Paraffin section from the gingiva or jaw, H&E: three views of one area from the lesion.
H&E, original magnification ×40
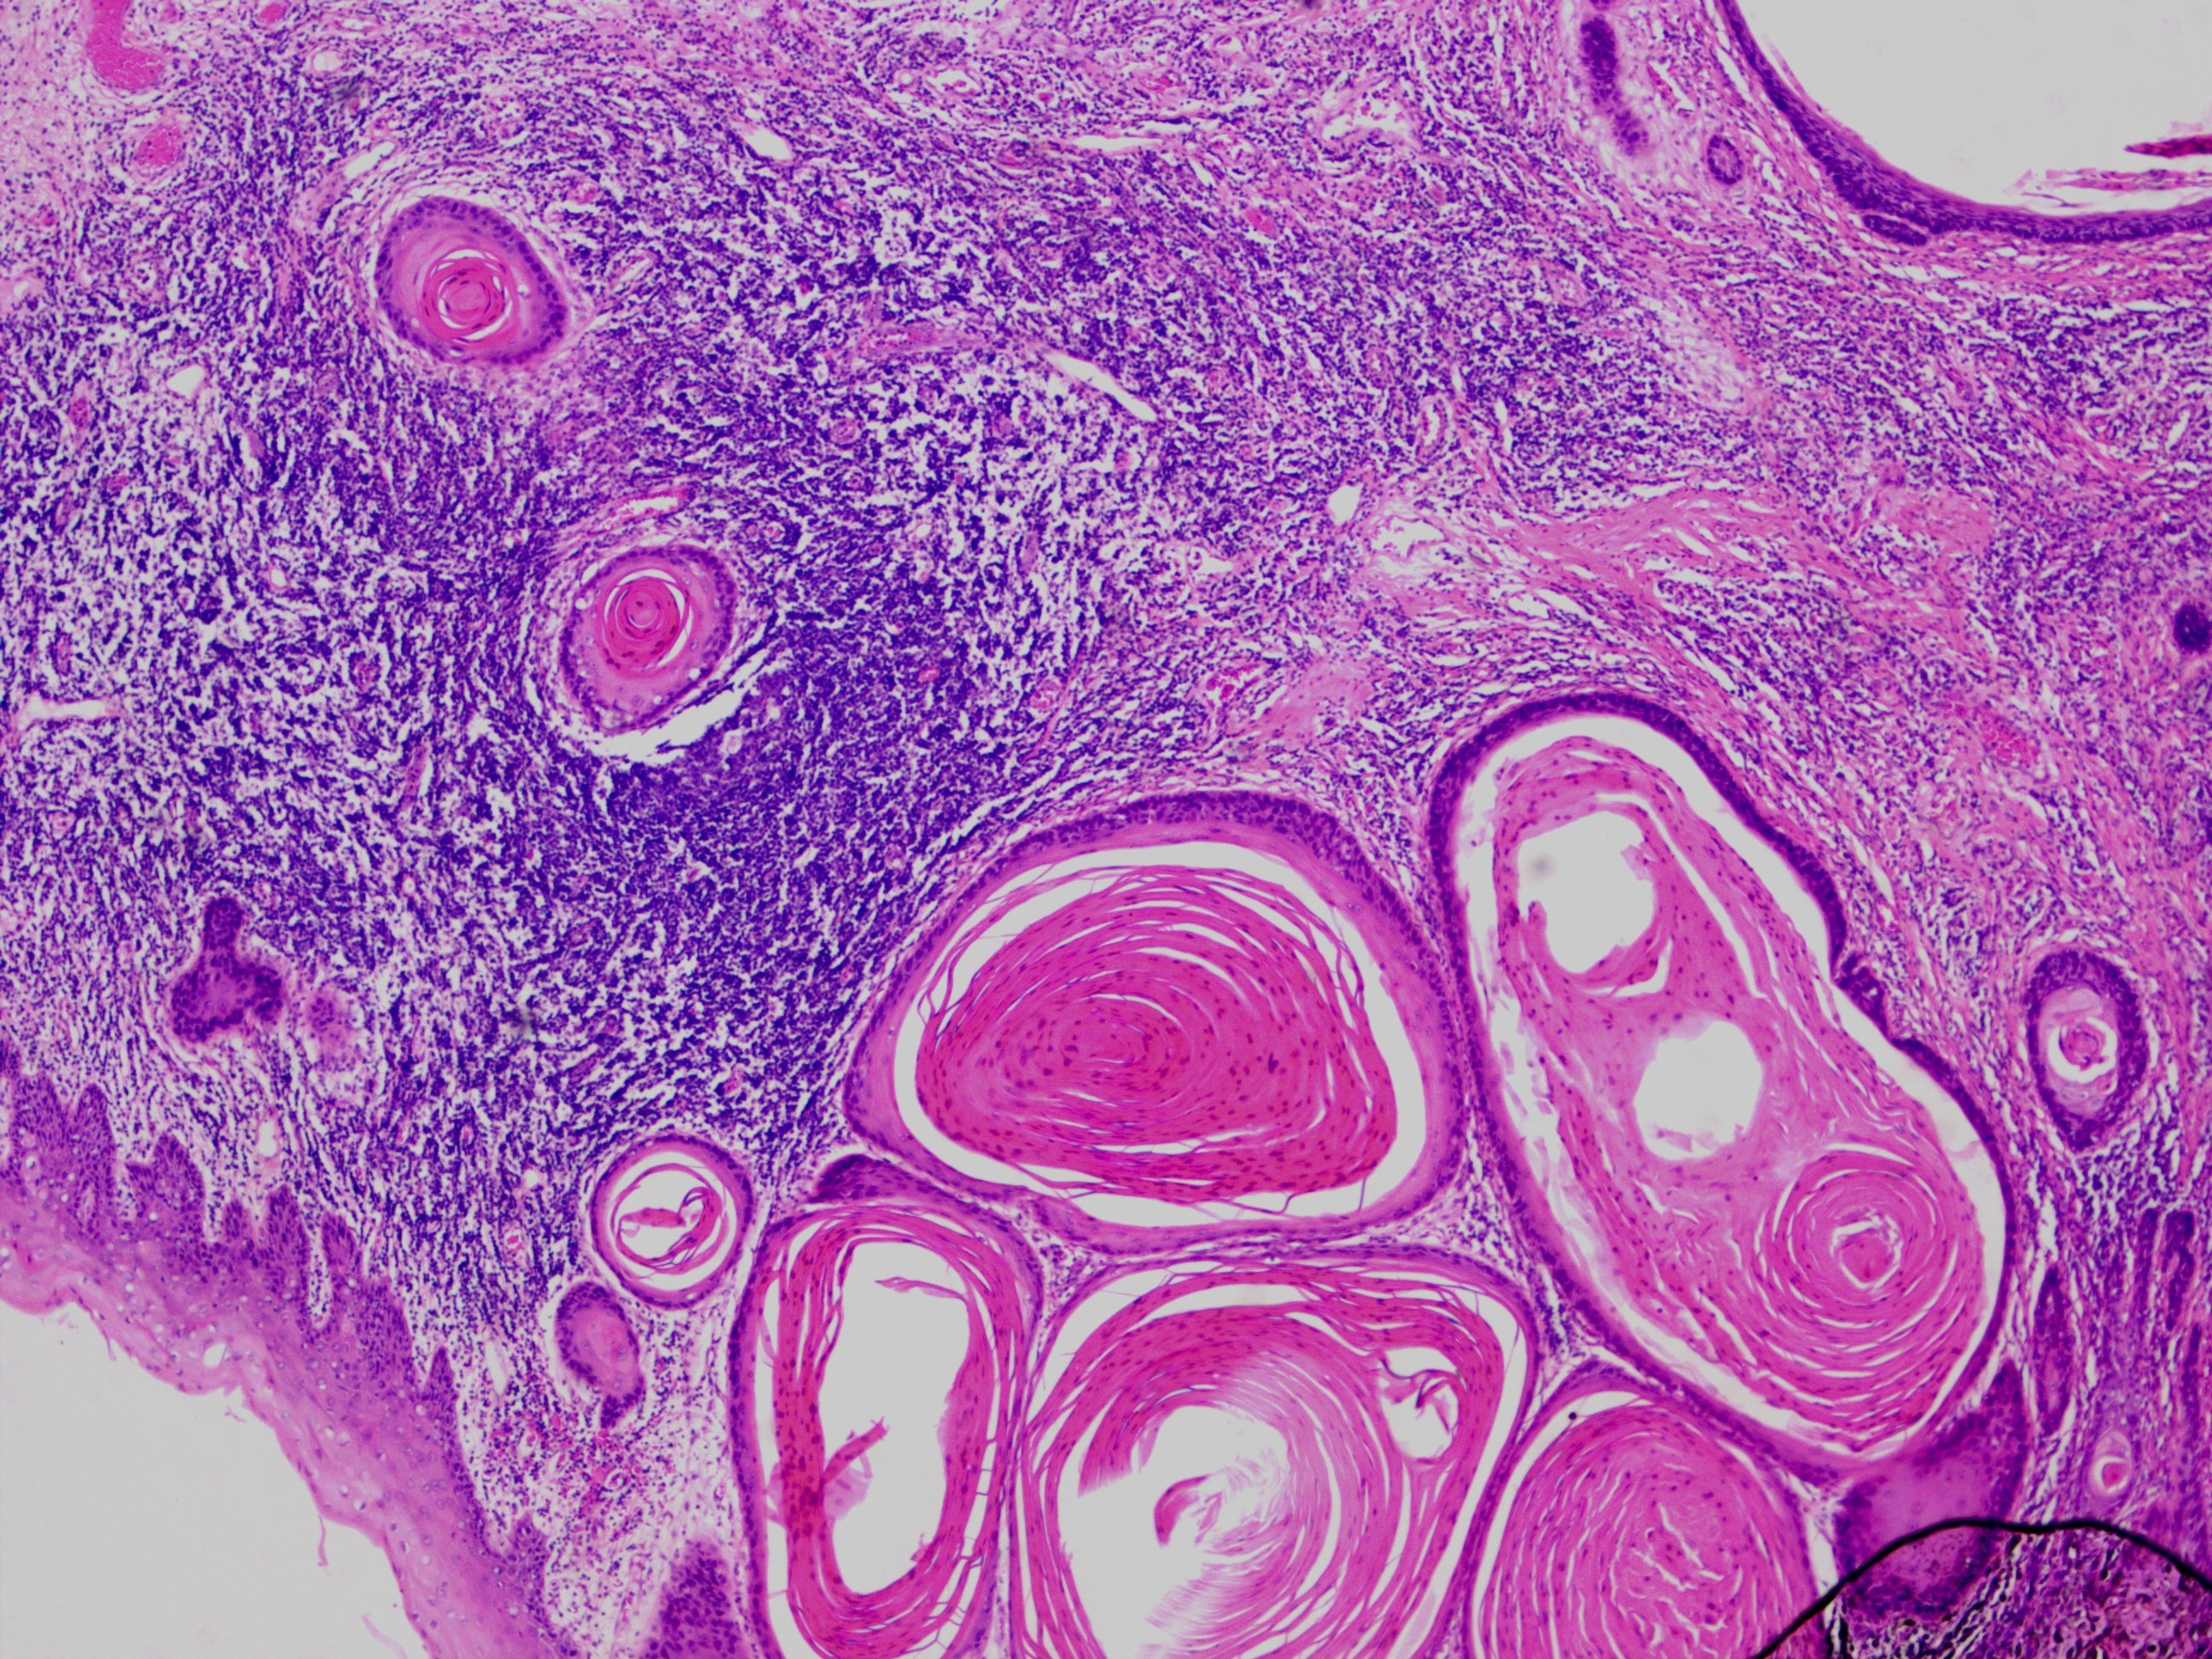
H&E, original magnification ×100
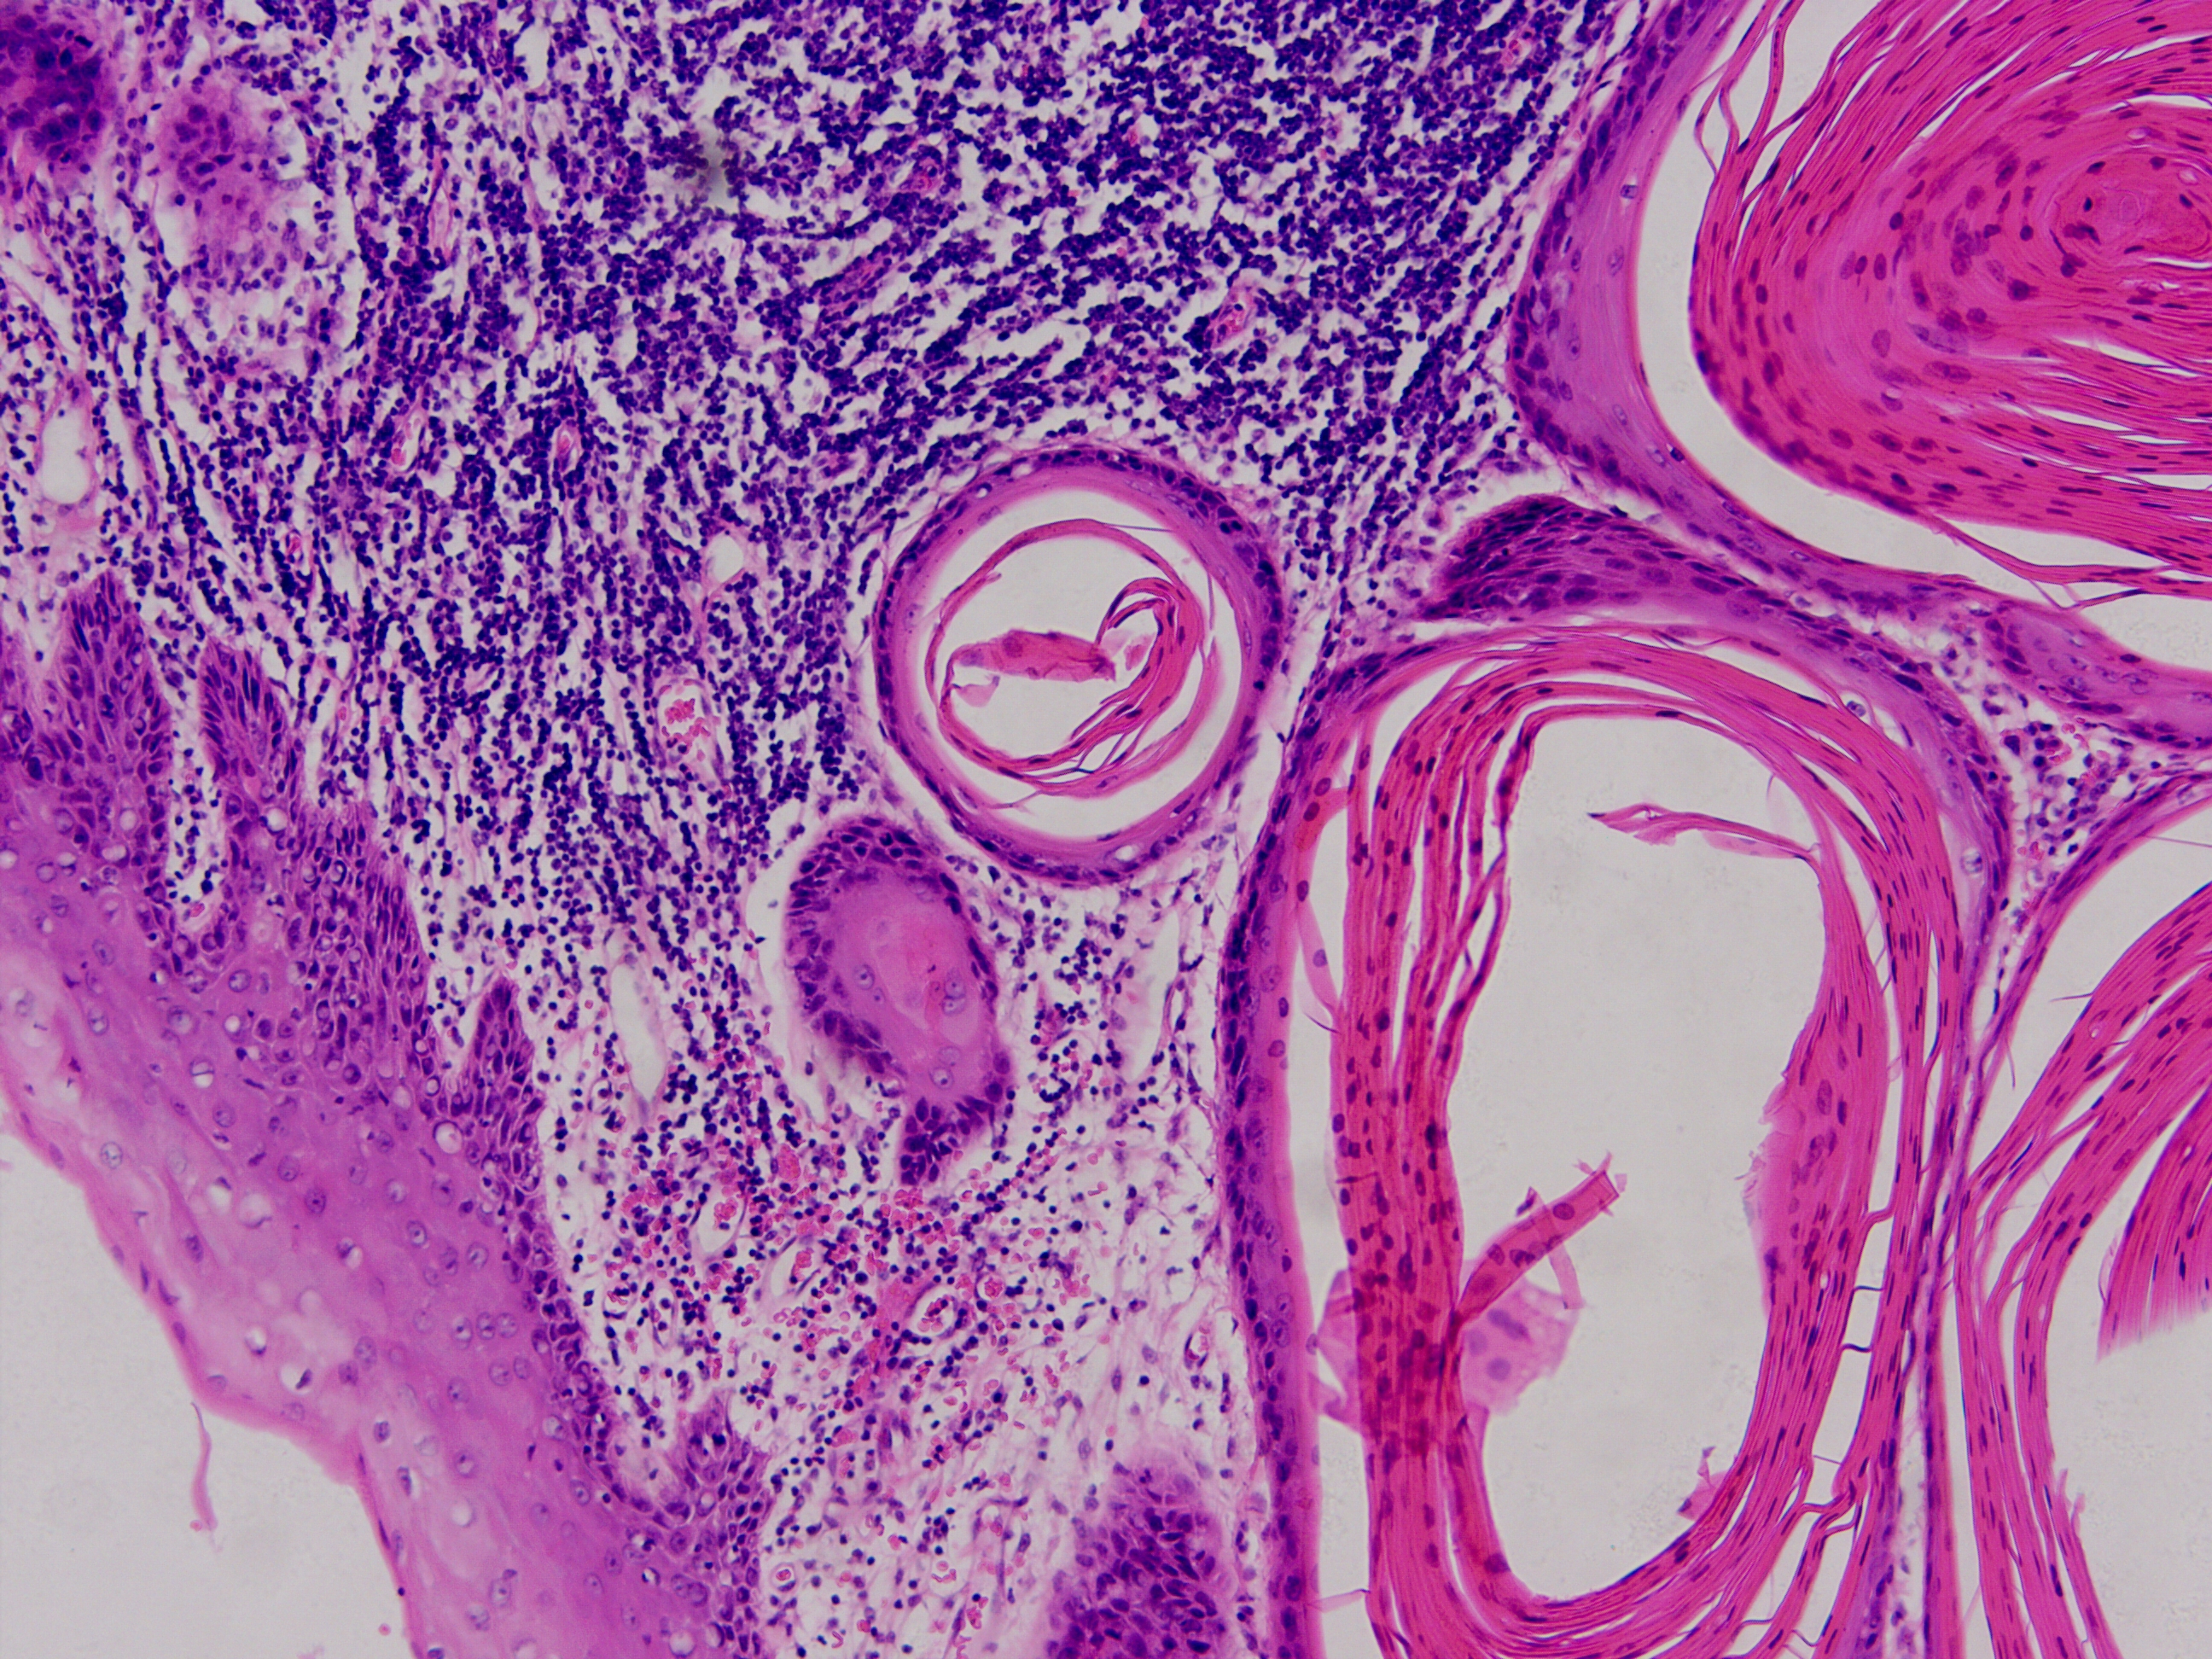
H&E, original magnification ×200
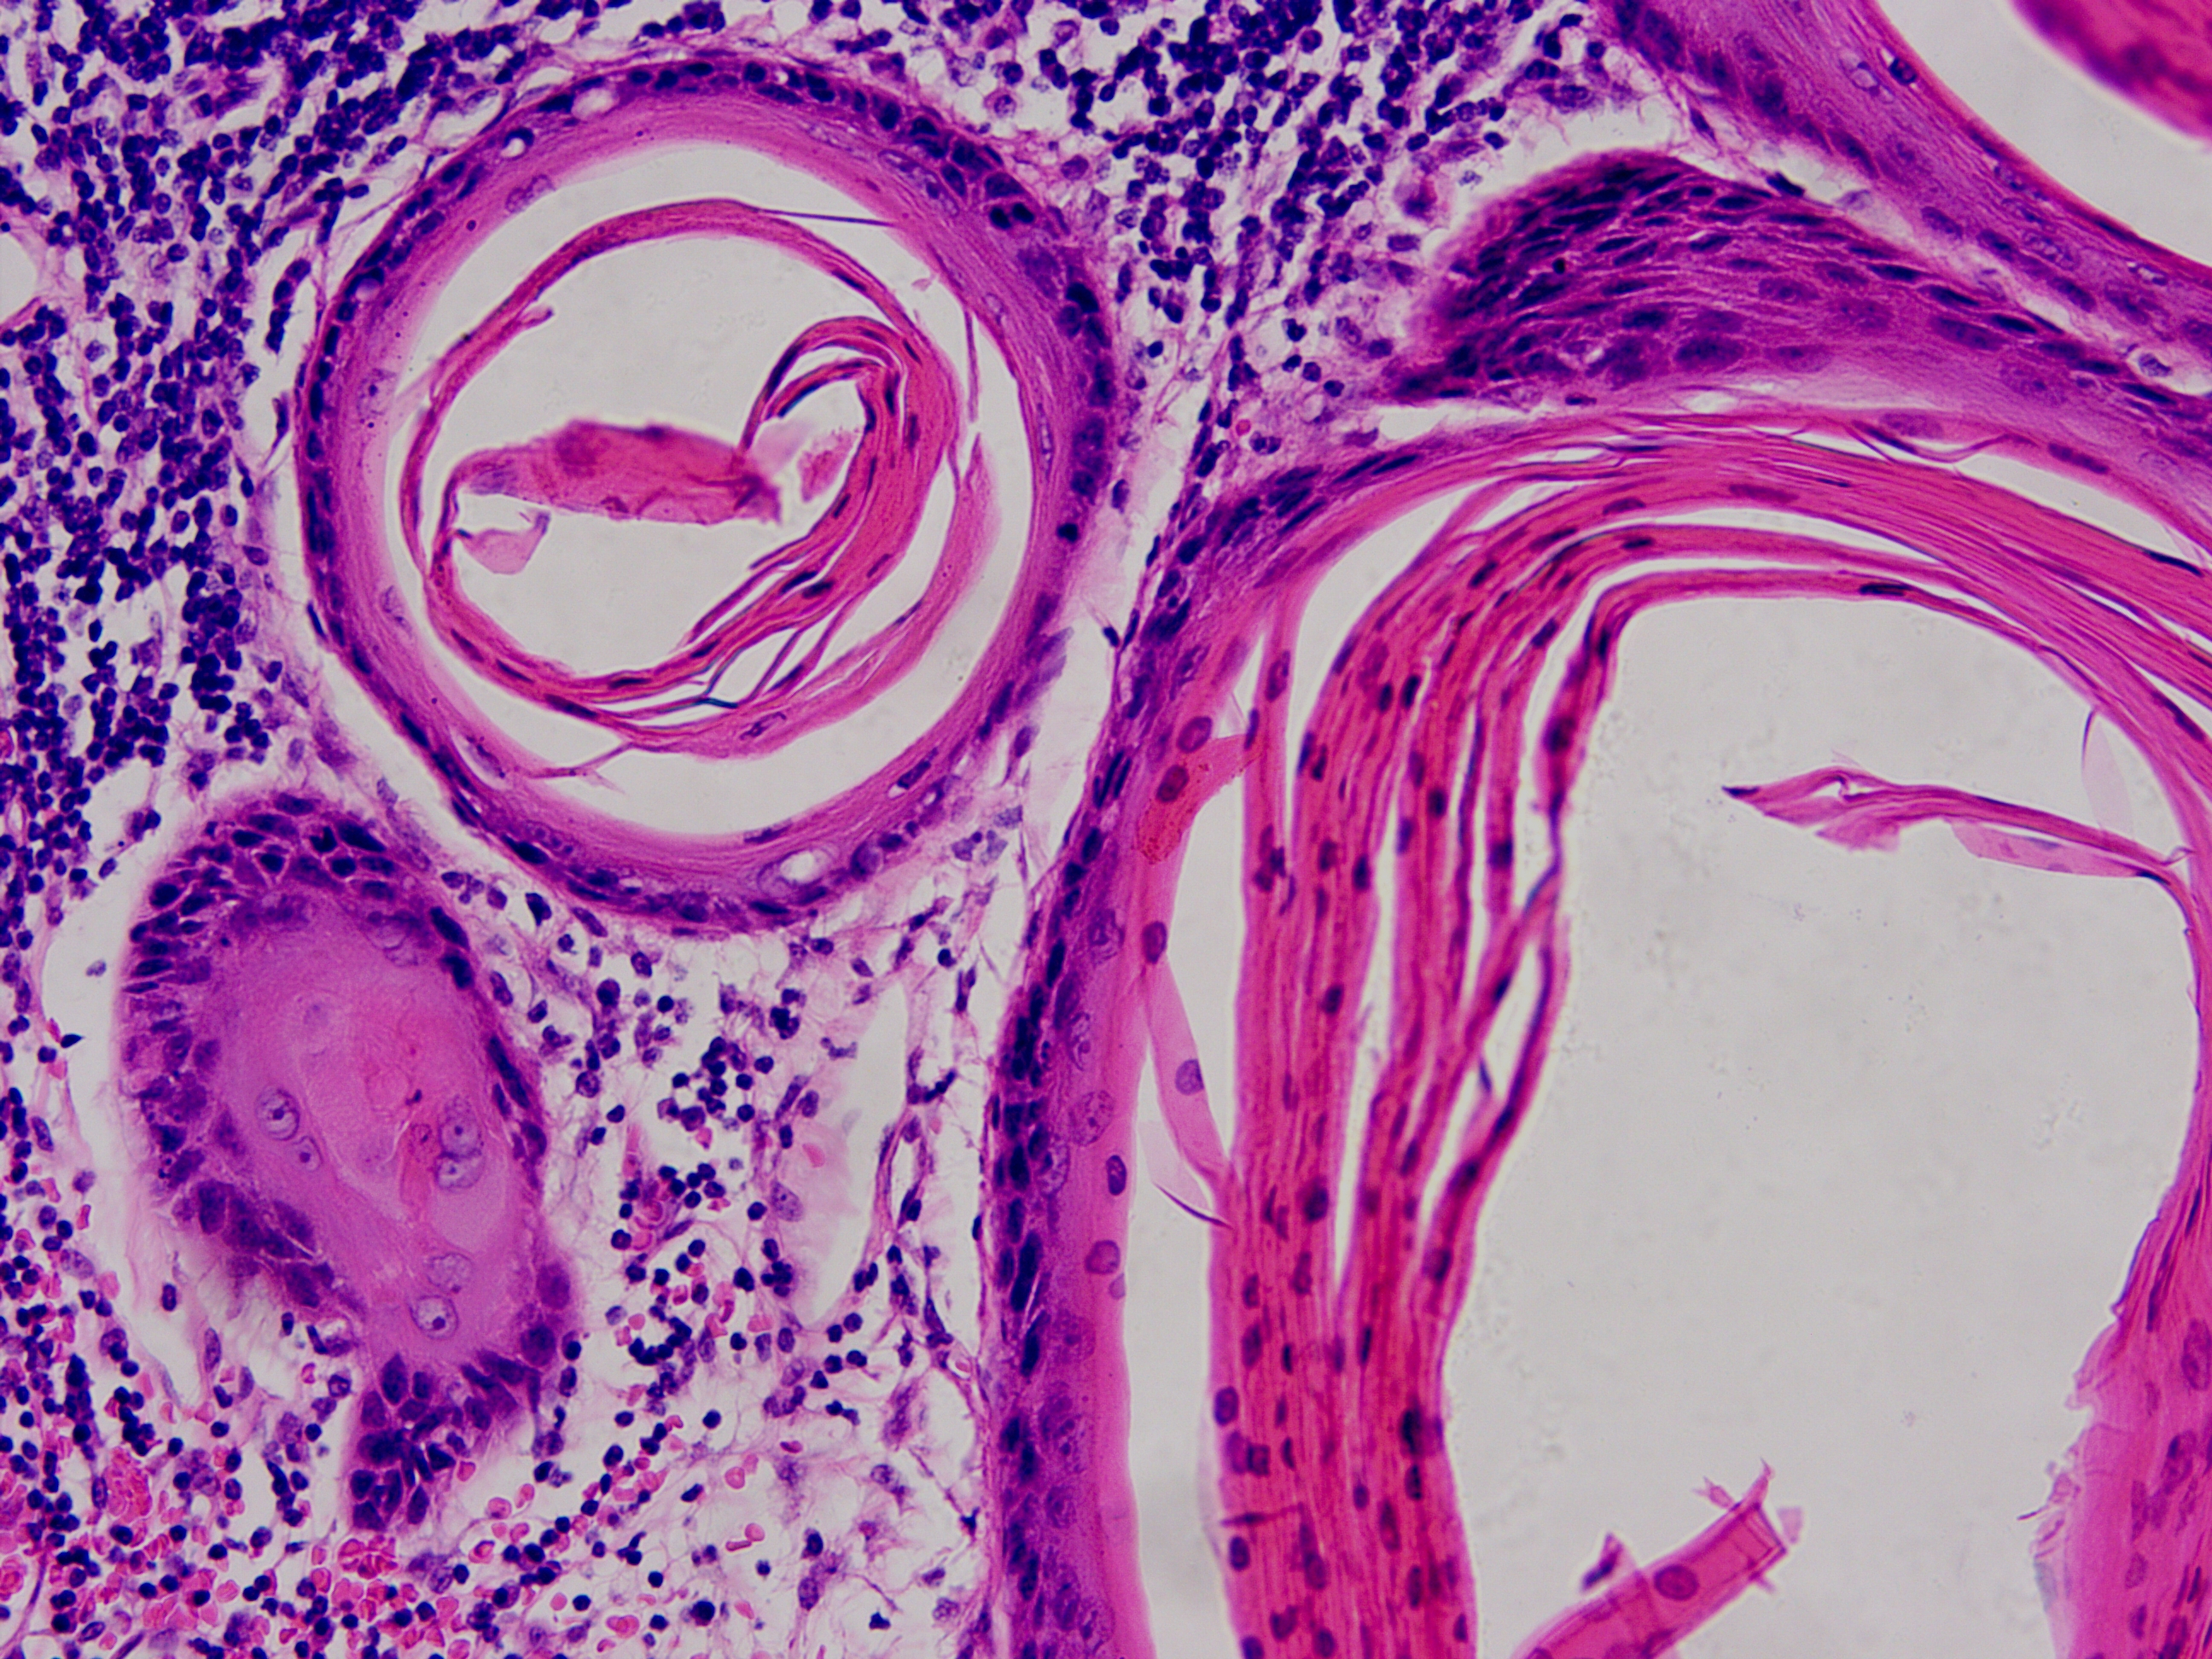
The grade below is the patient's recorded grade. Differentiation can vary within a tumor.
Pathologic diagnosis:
Squamous cell carcinoma (SCC), well differentiated.